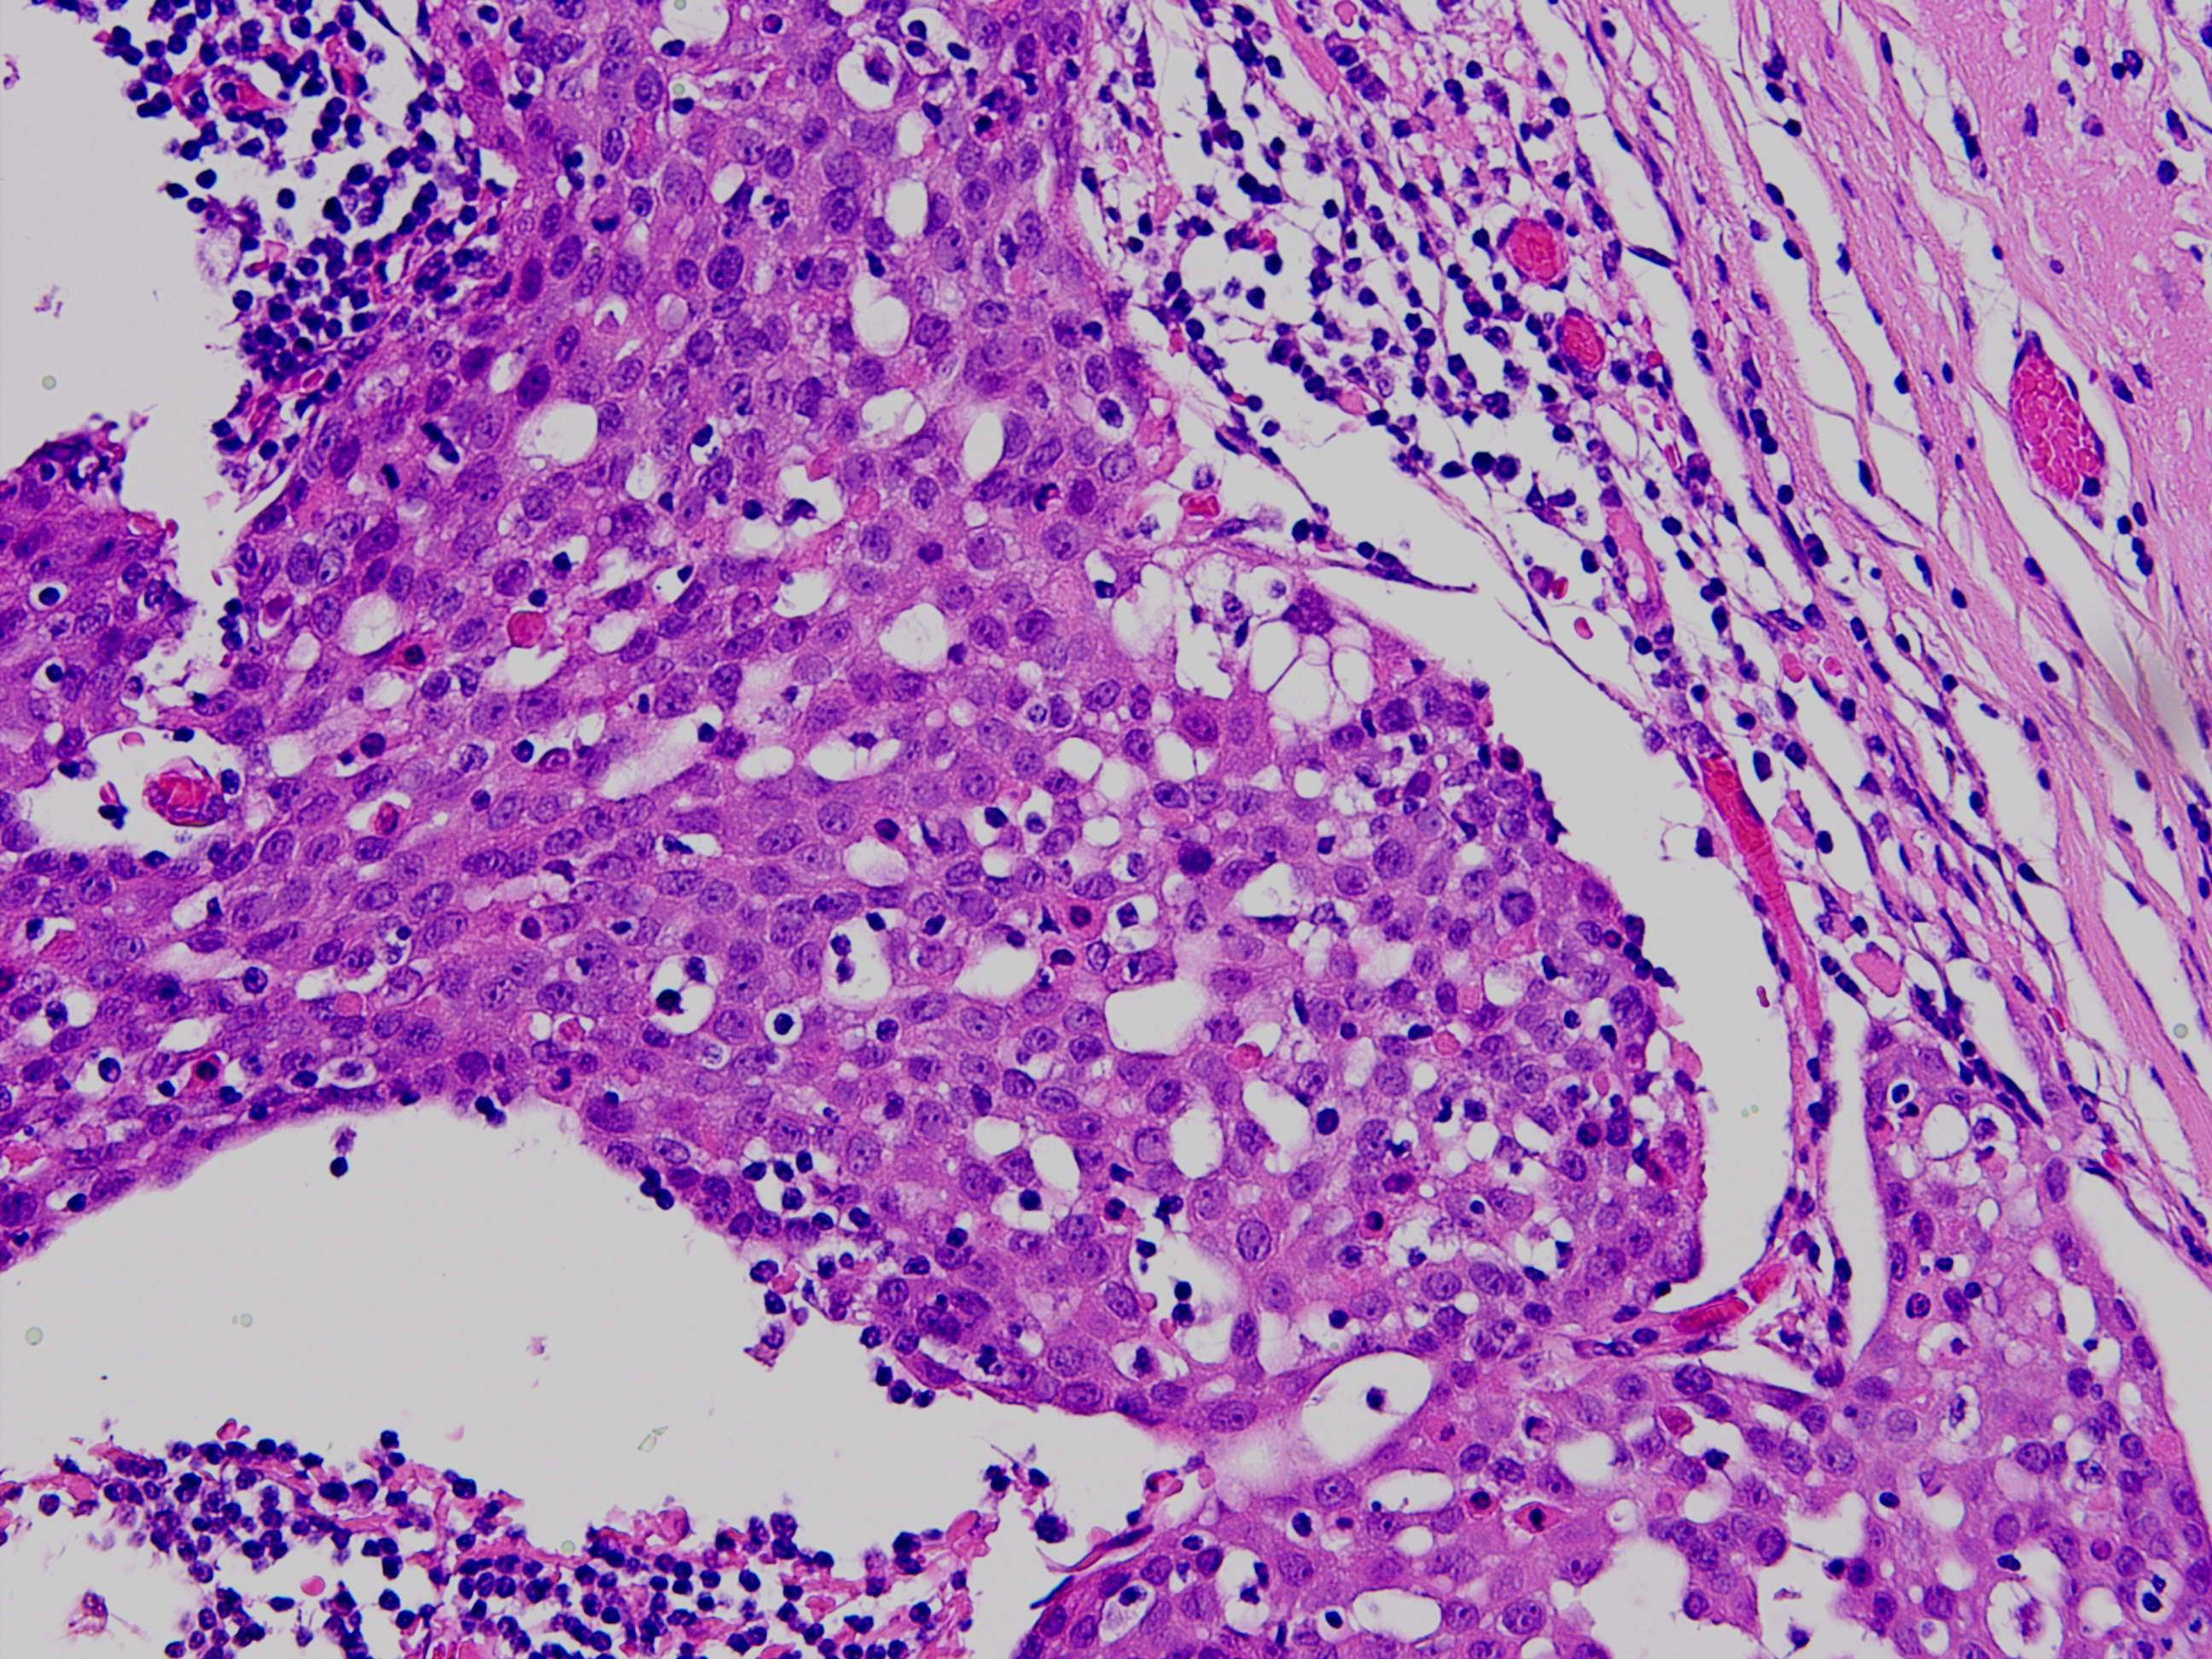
(H&E, total magnification 200×)
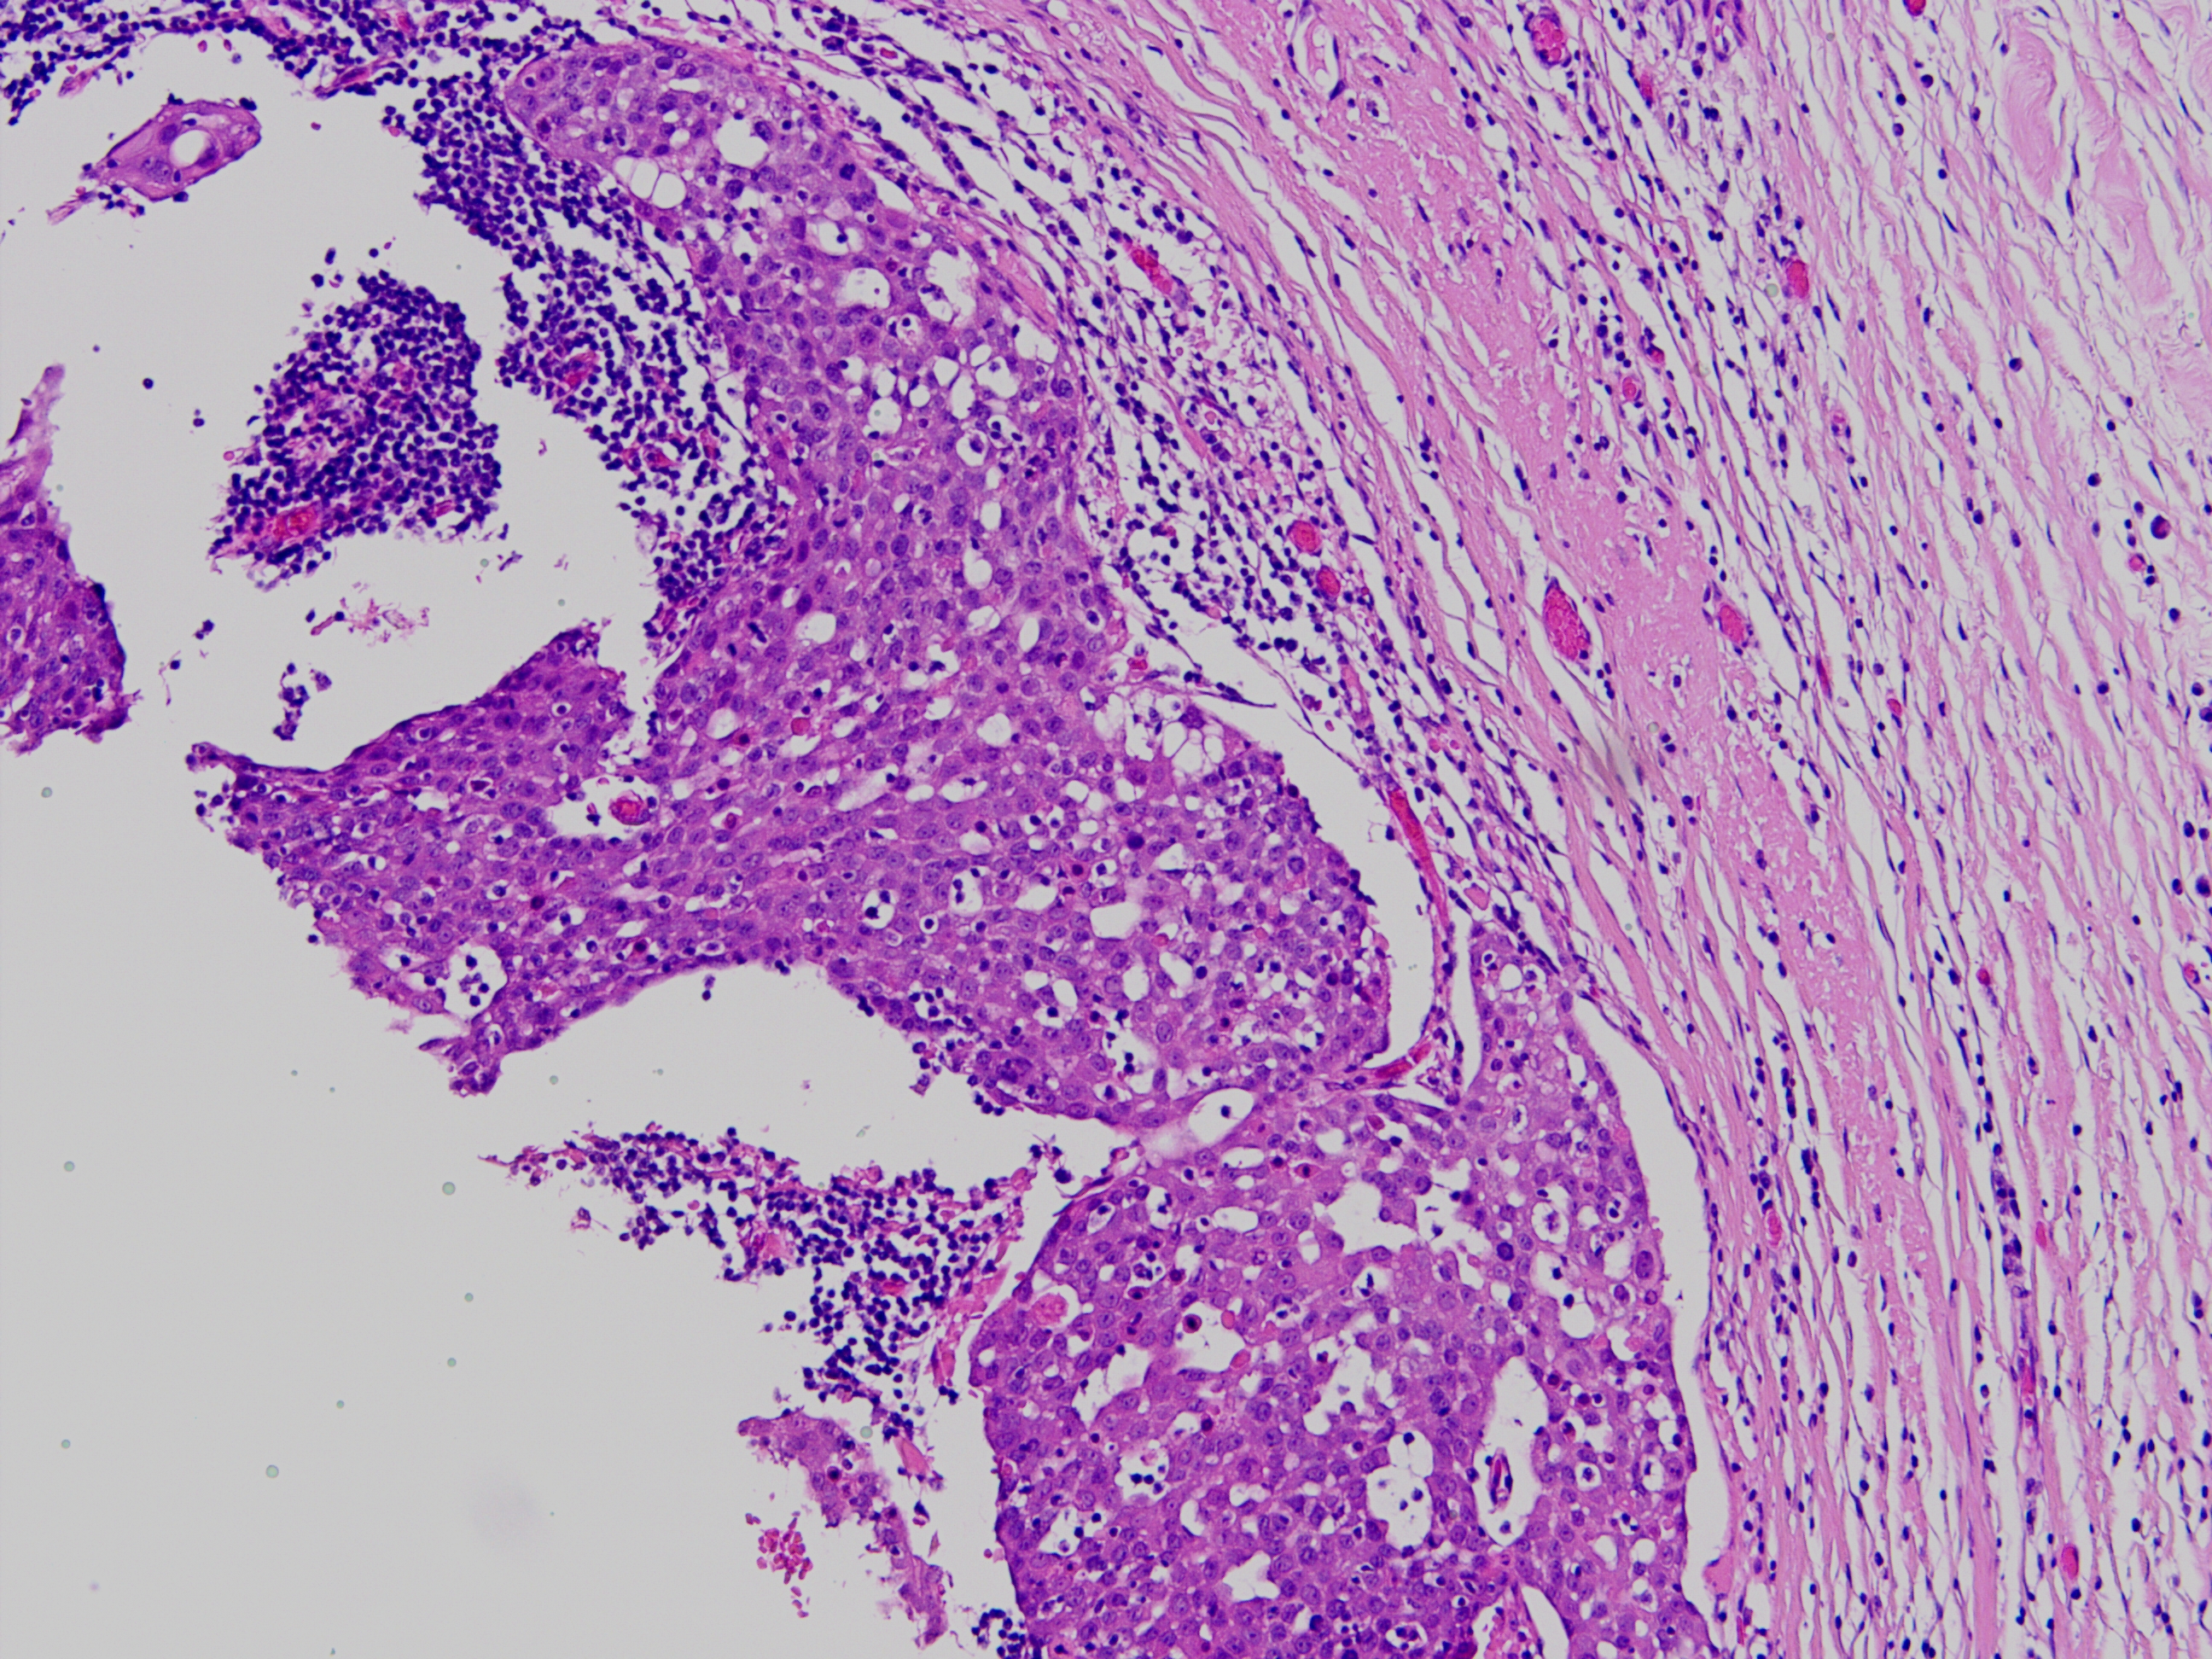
(H&E, total magnification 100×)
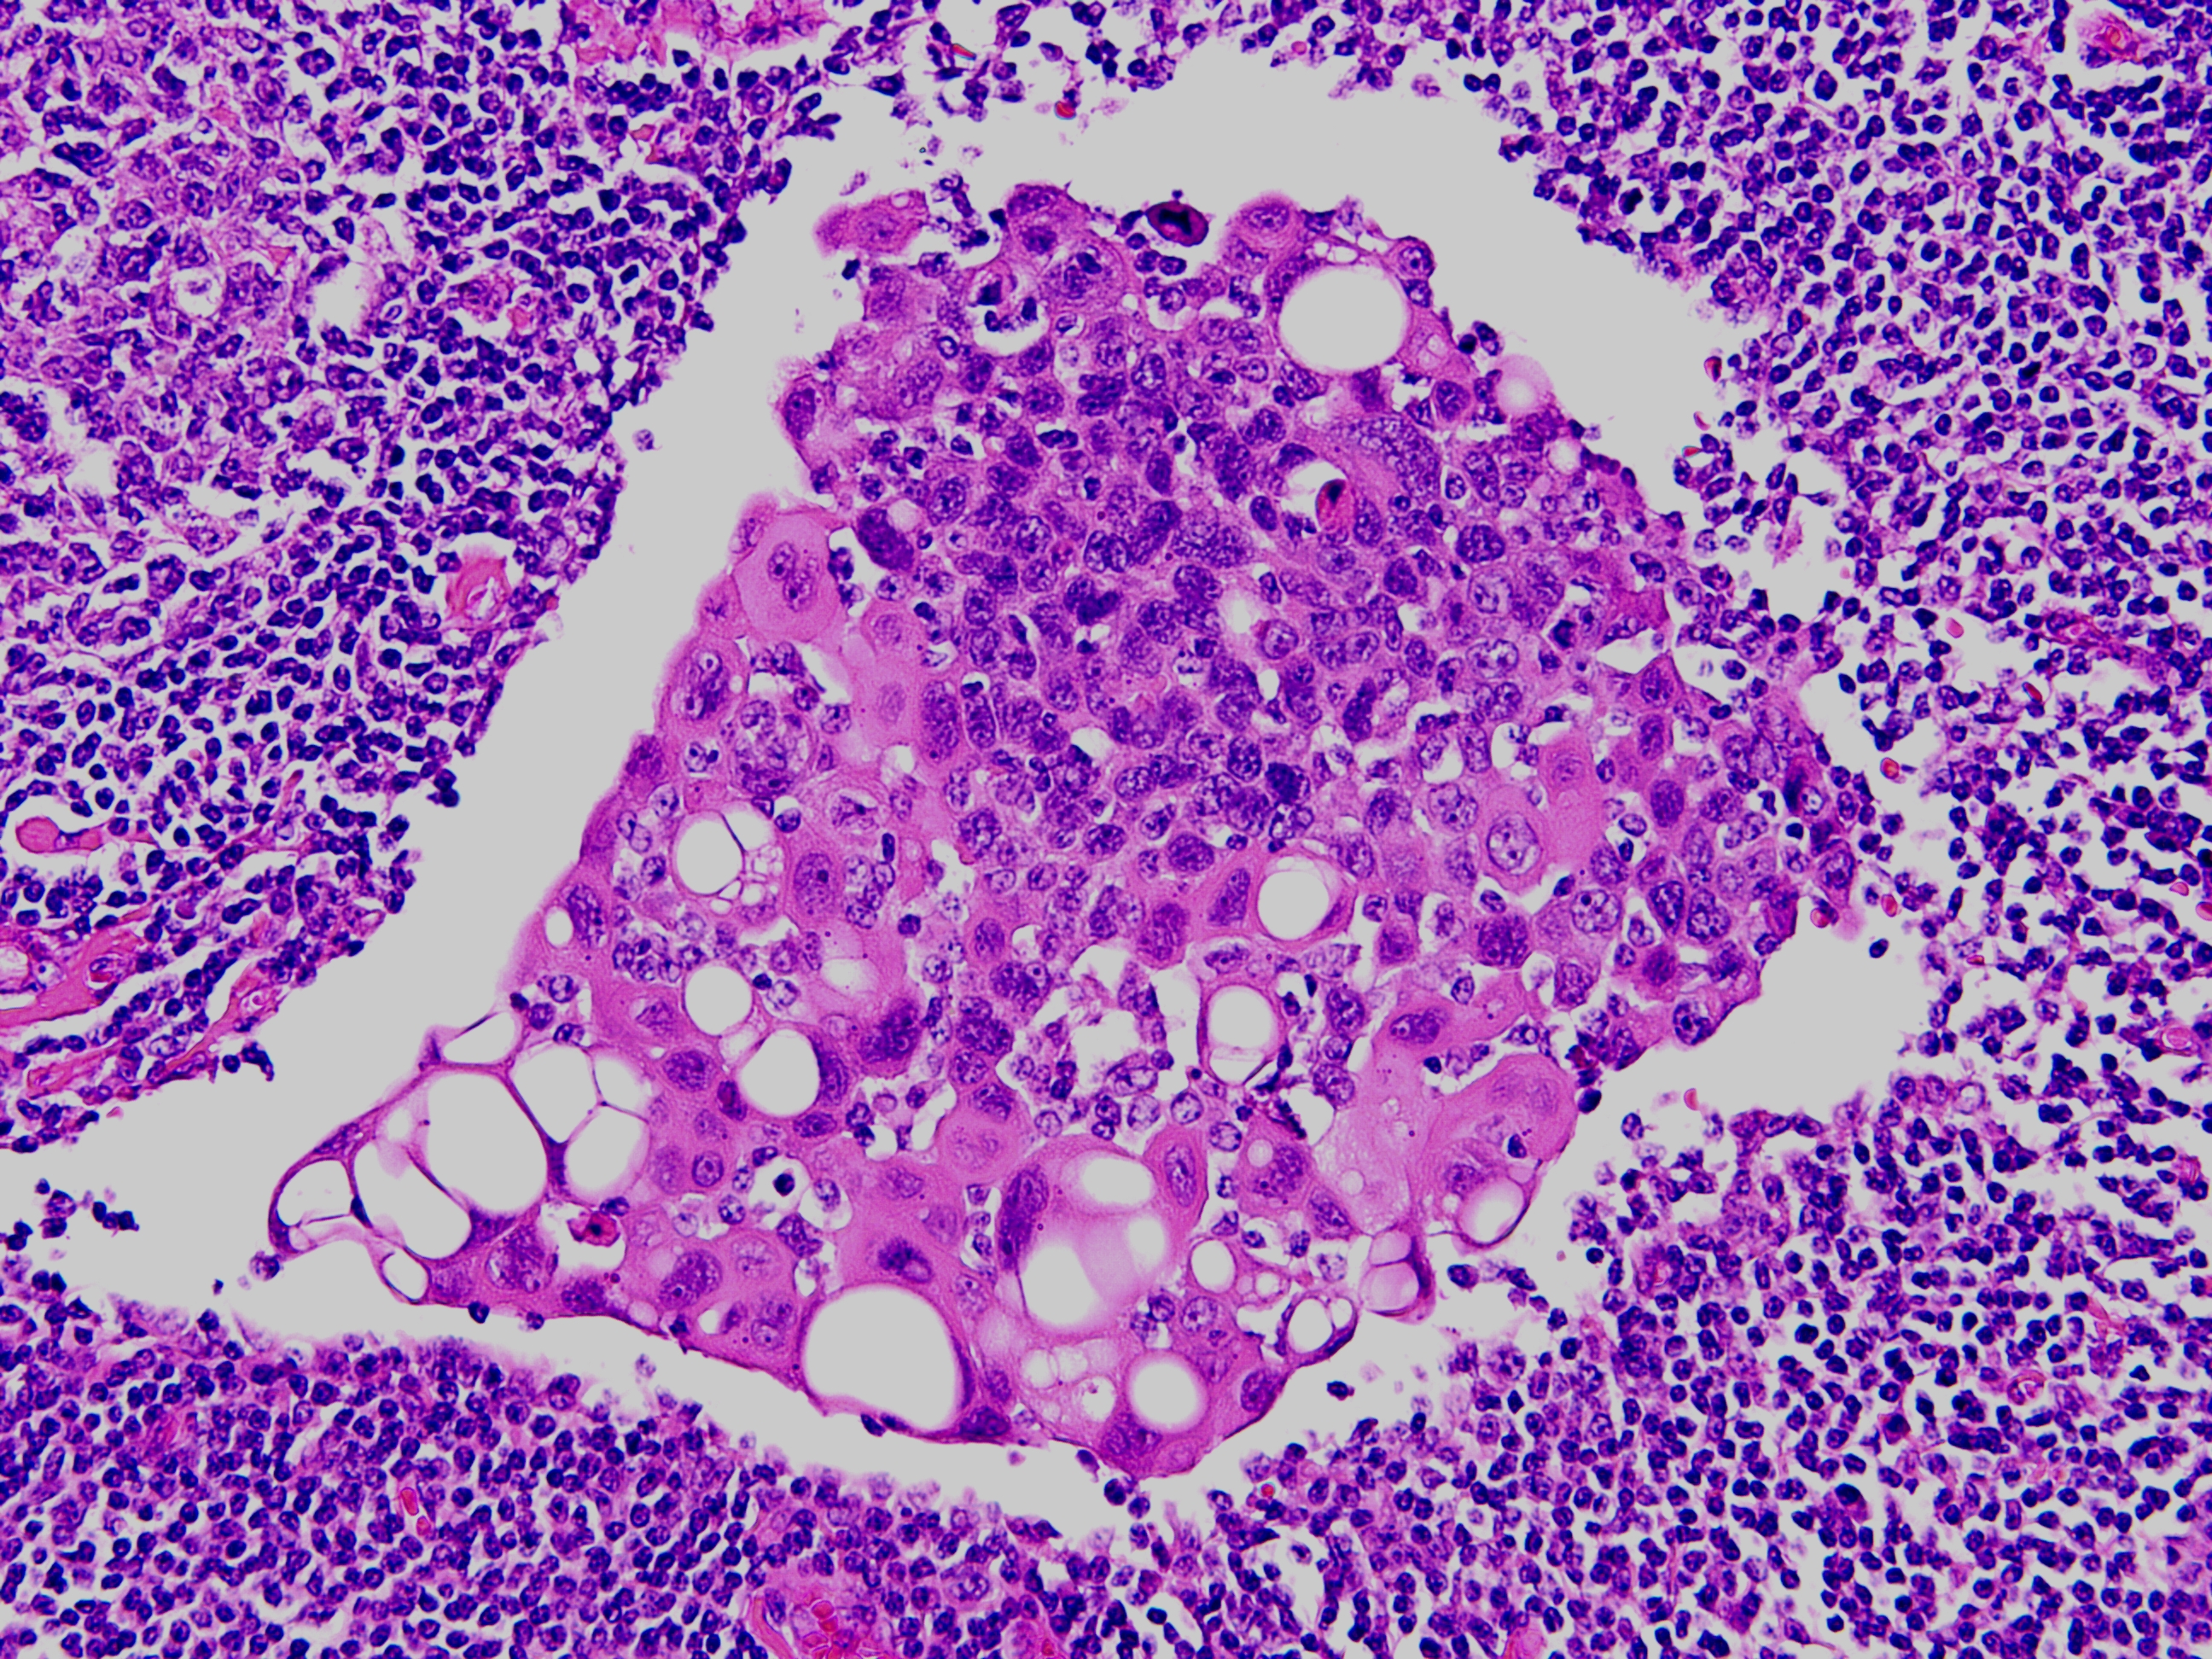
H&E section from the oral cavity or oropharynx showing the central part of the tumor.
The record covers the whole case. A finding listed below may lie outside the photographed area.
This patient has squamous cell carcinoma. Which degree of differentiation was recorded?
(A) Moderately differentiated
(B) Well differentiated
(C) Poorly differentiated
Answer: (C) Poorly differentiated.
The record notes lymph node metastasis. There is no record of intravascular tumor emboli or perineural invasion. The resection margin was clear of tumor.